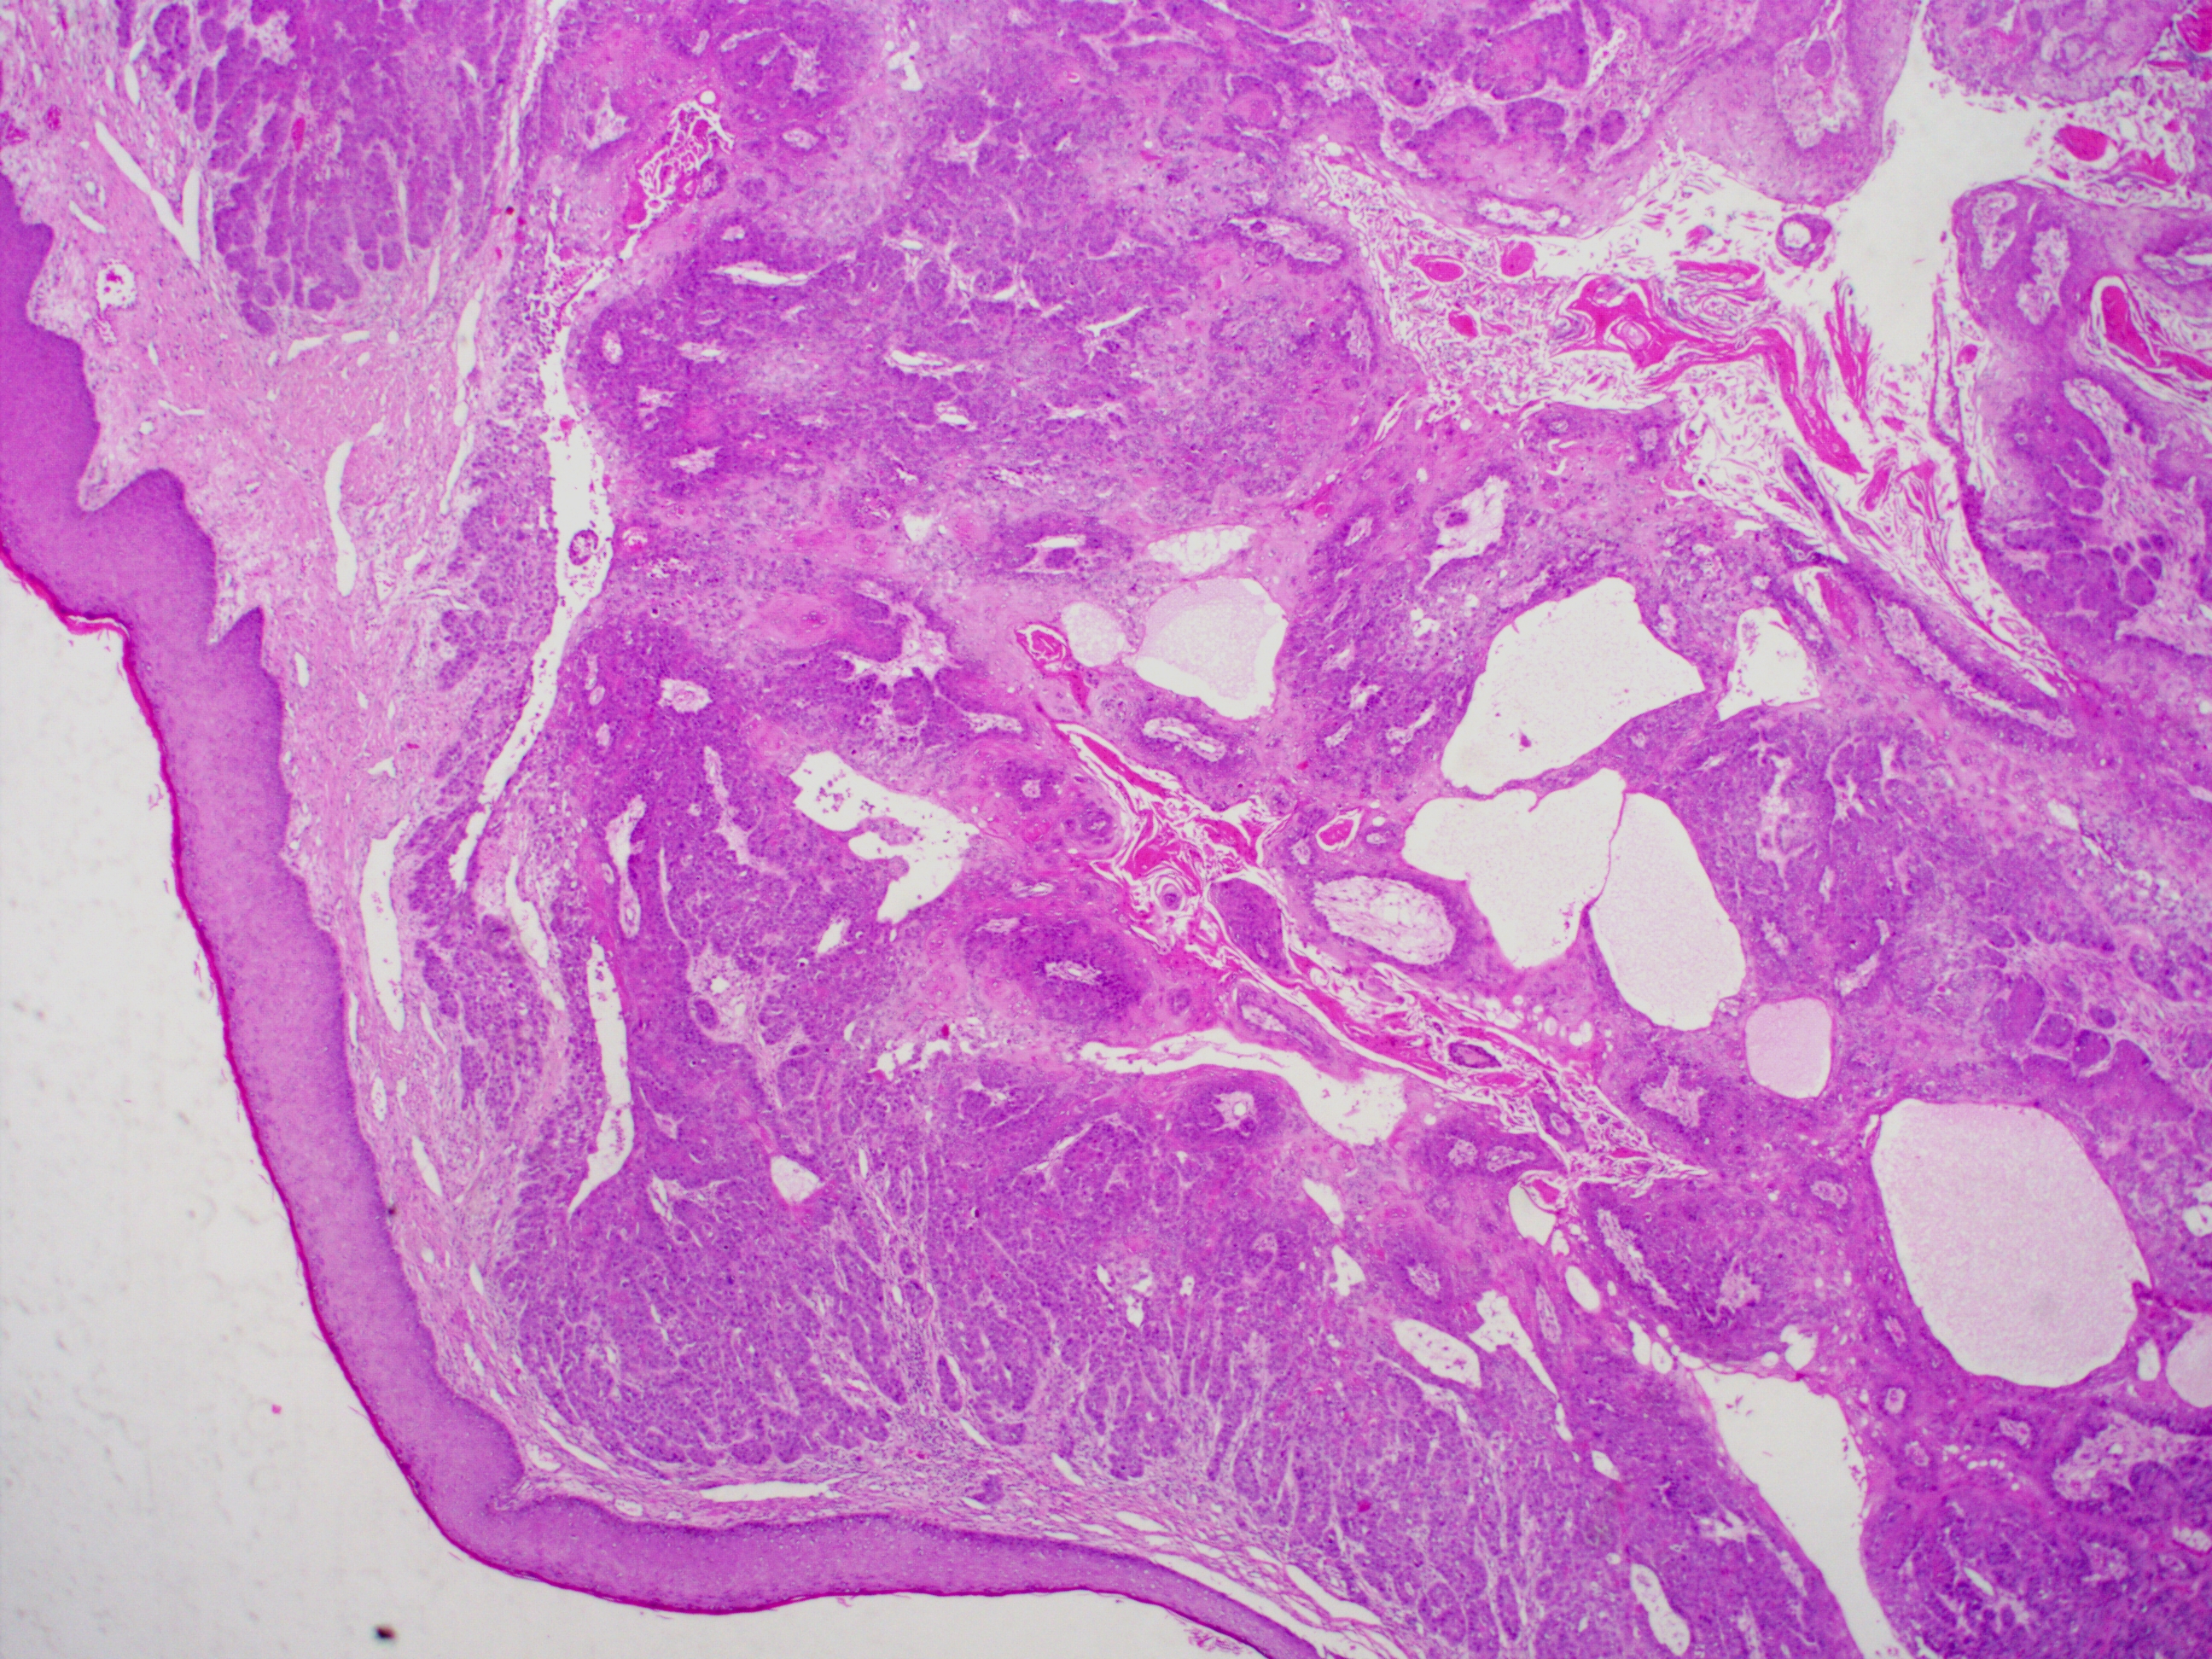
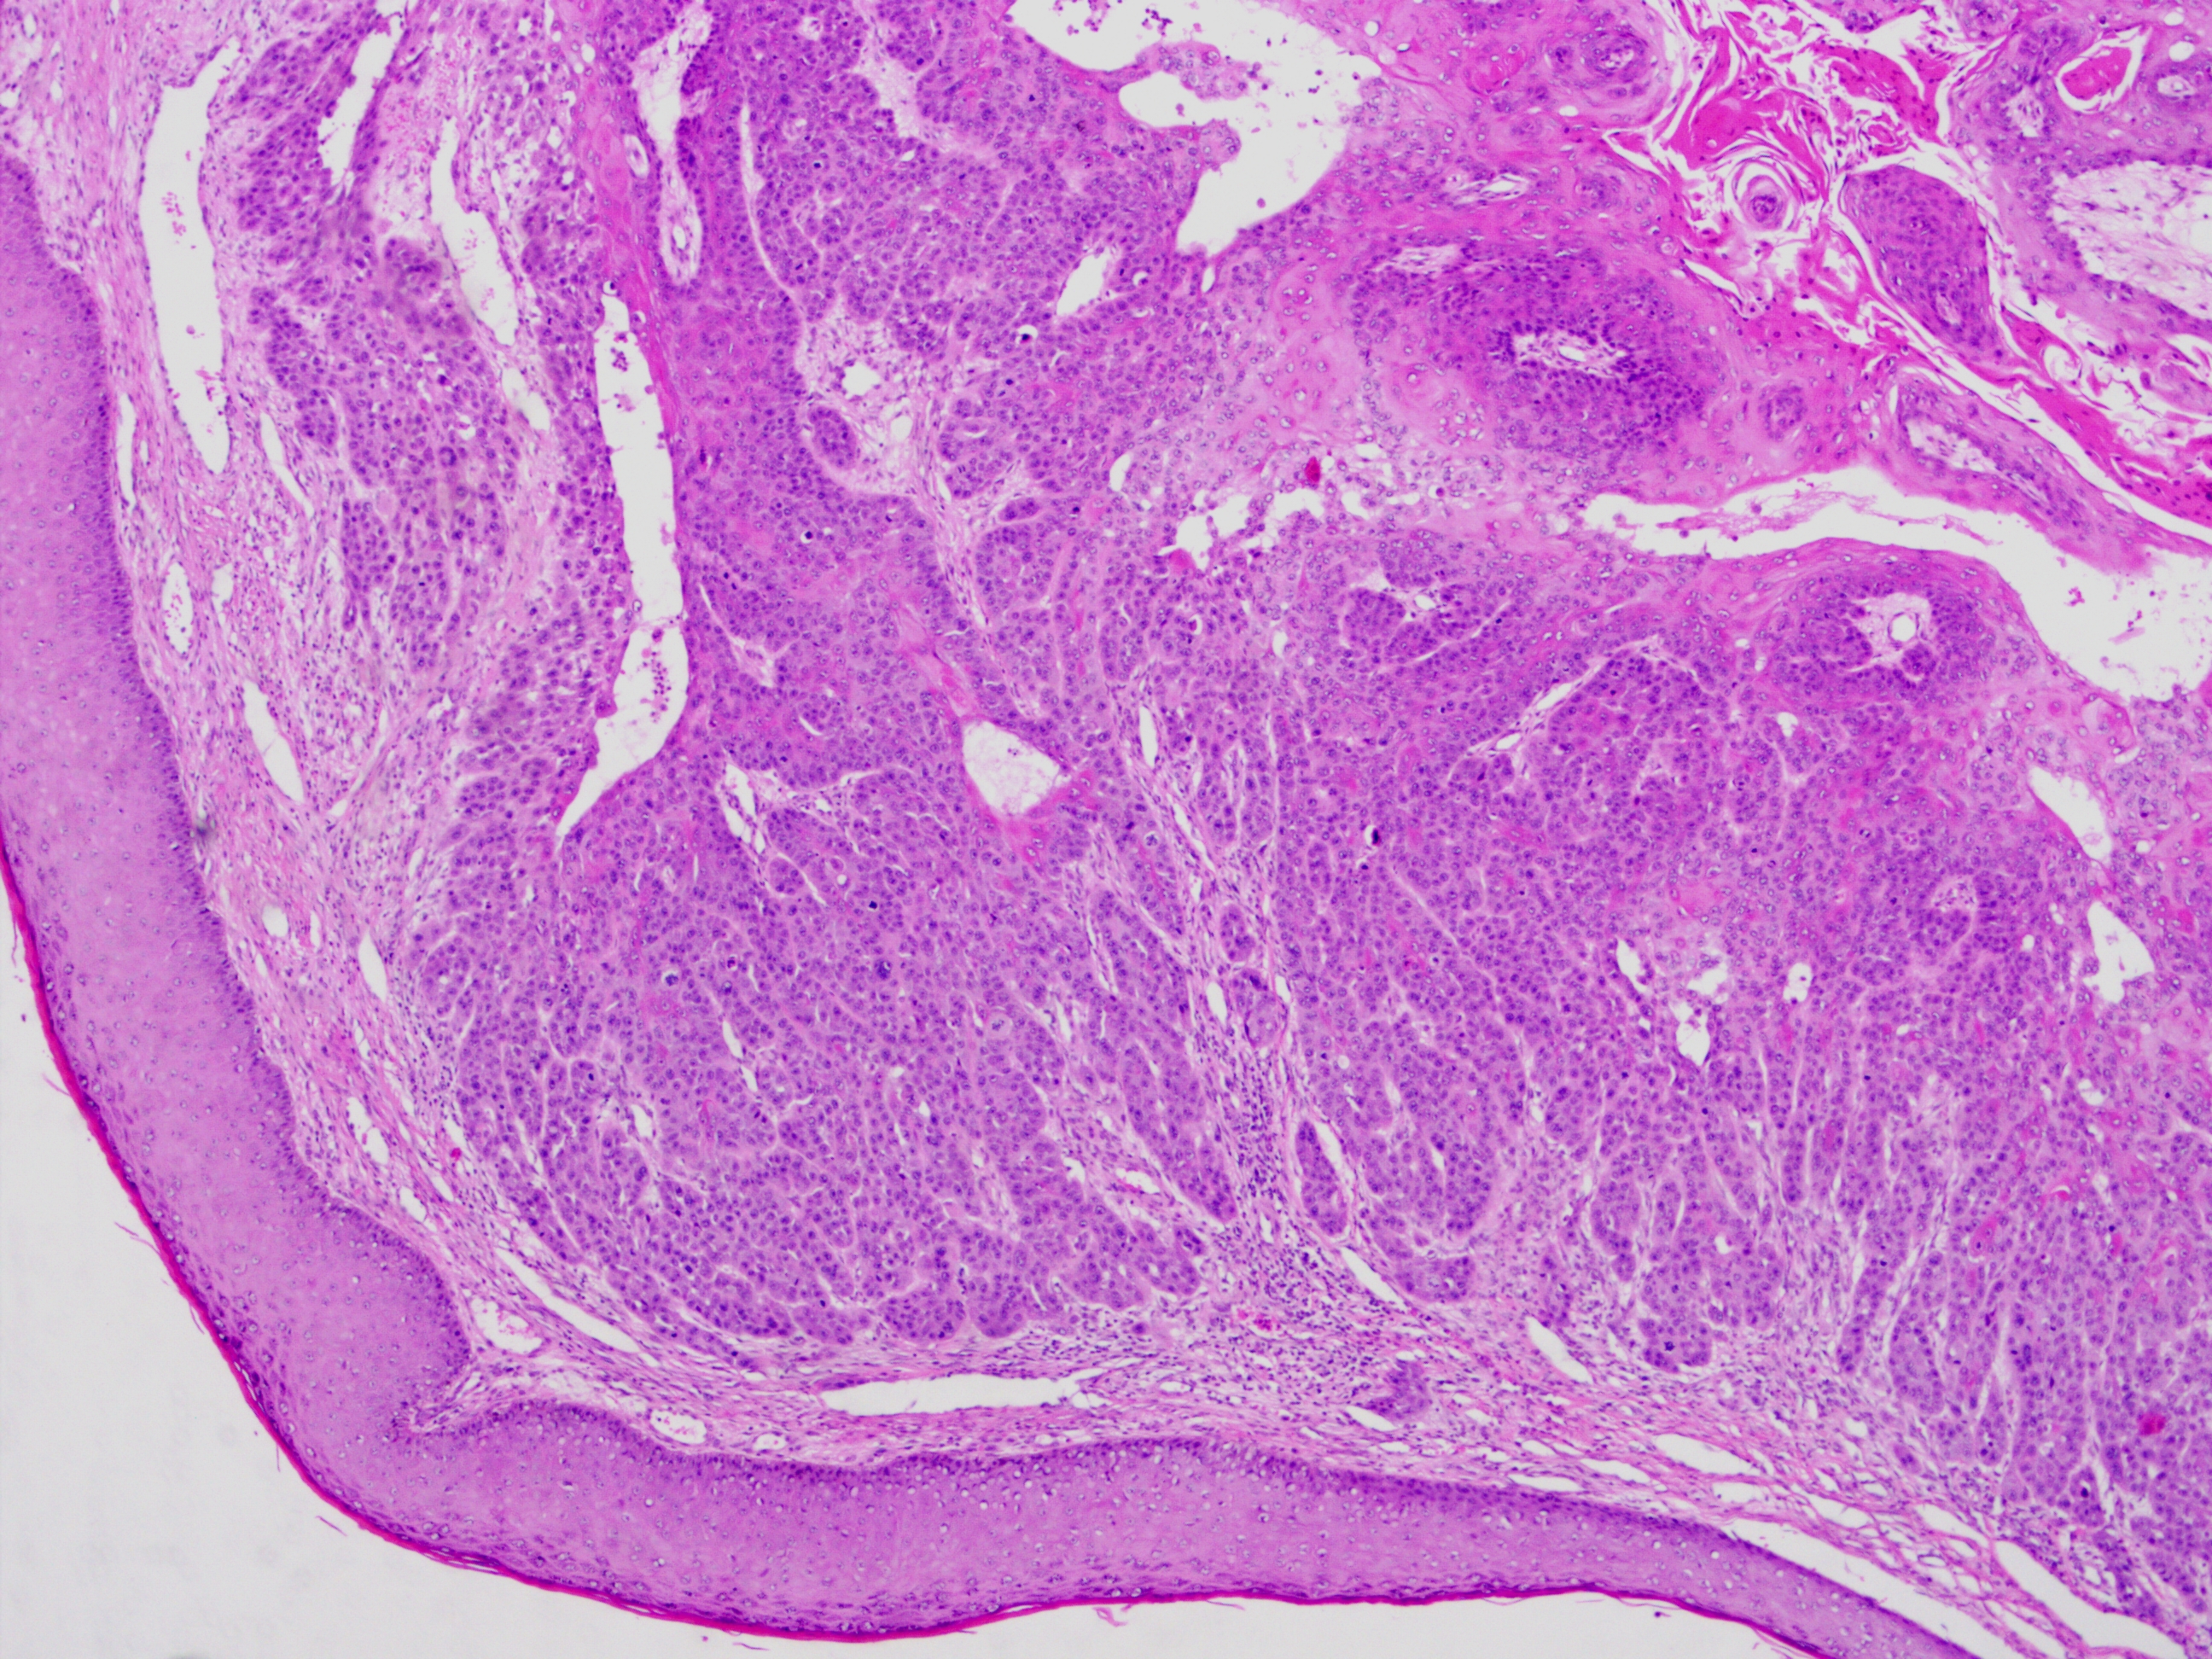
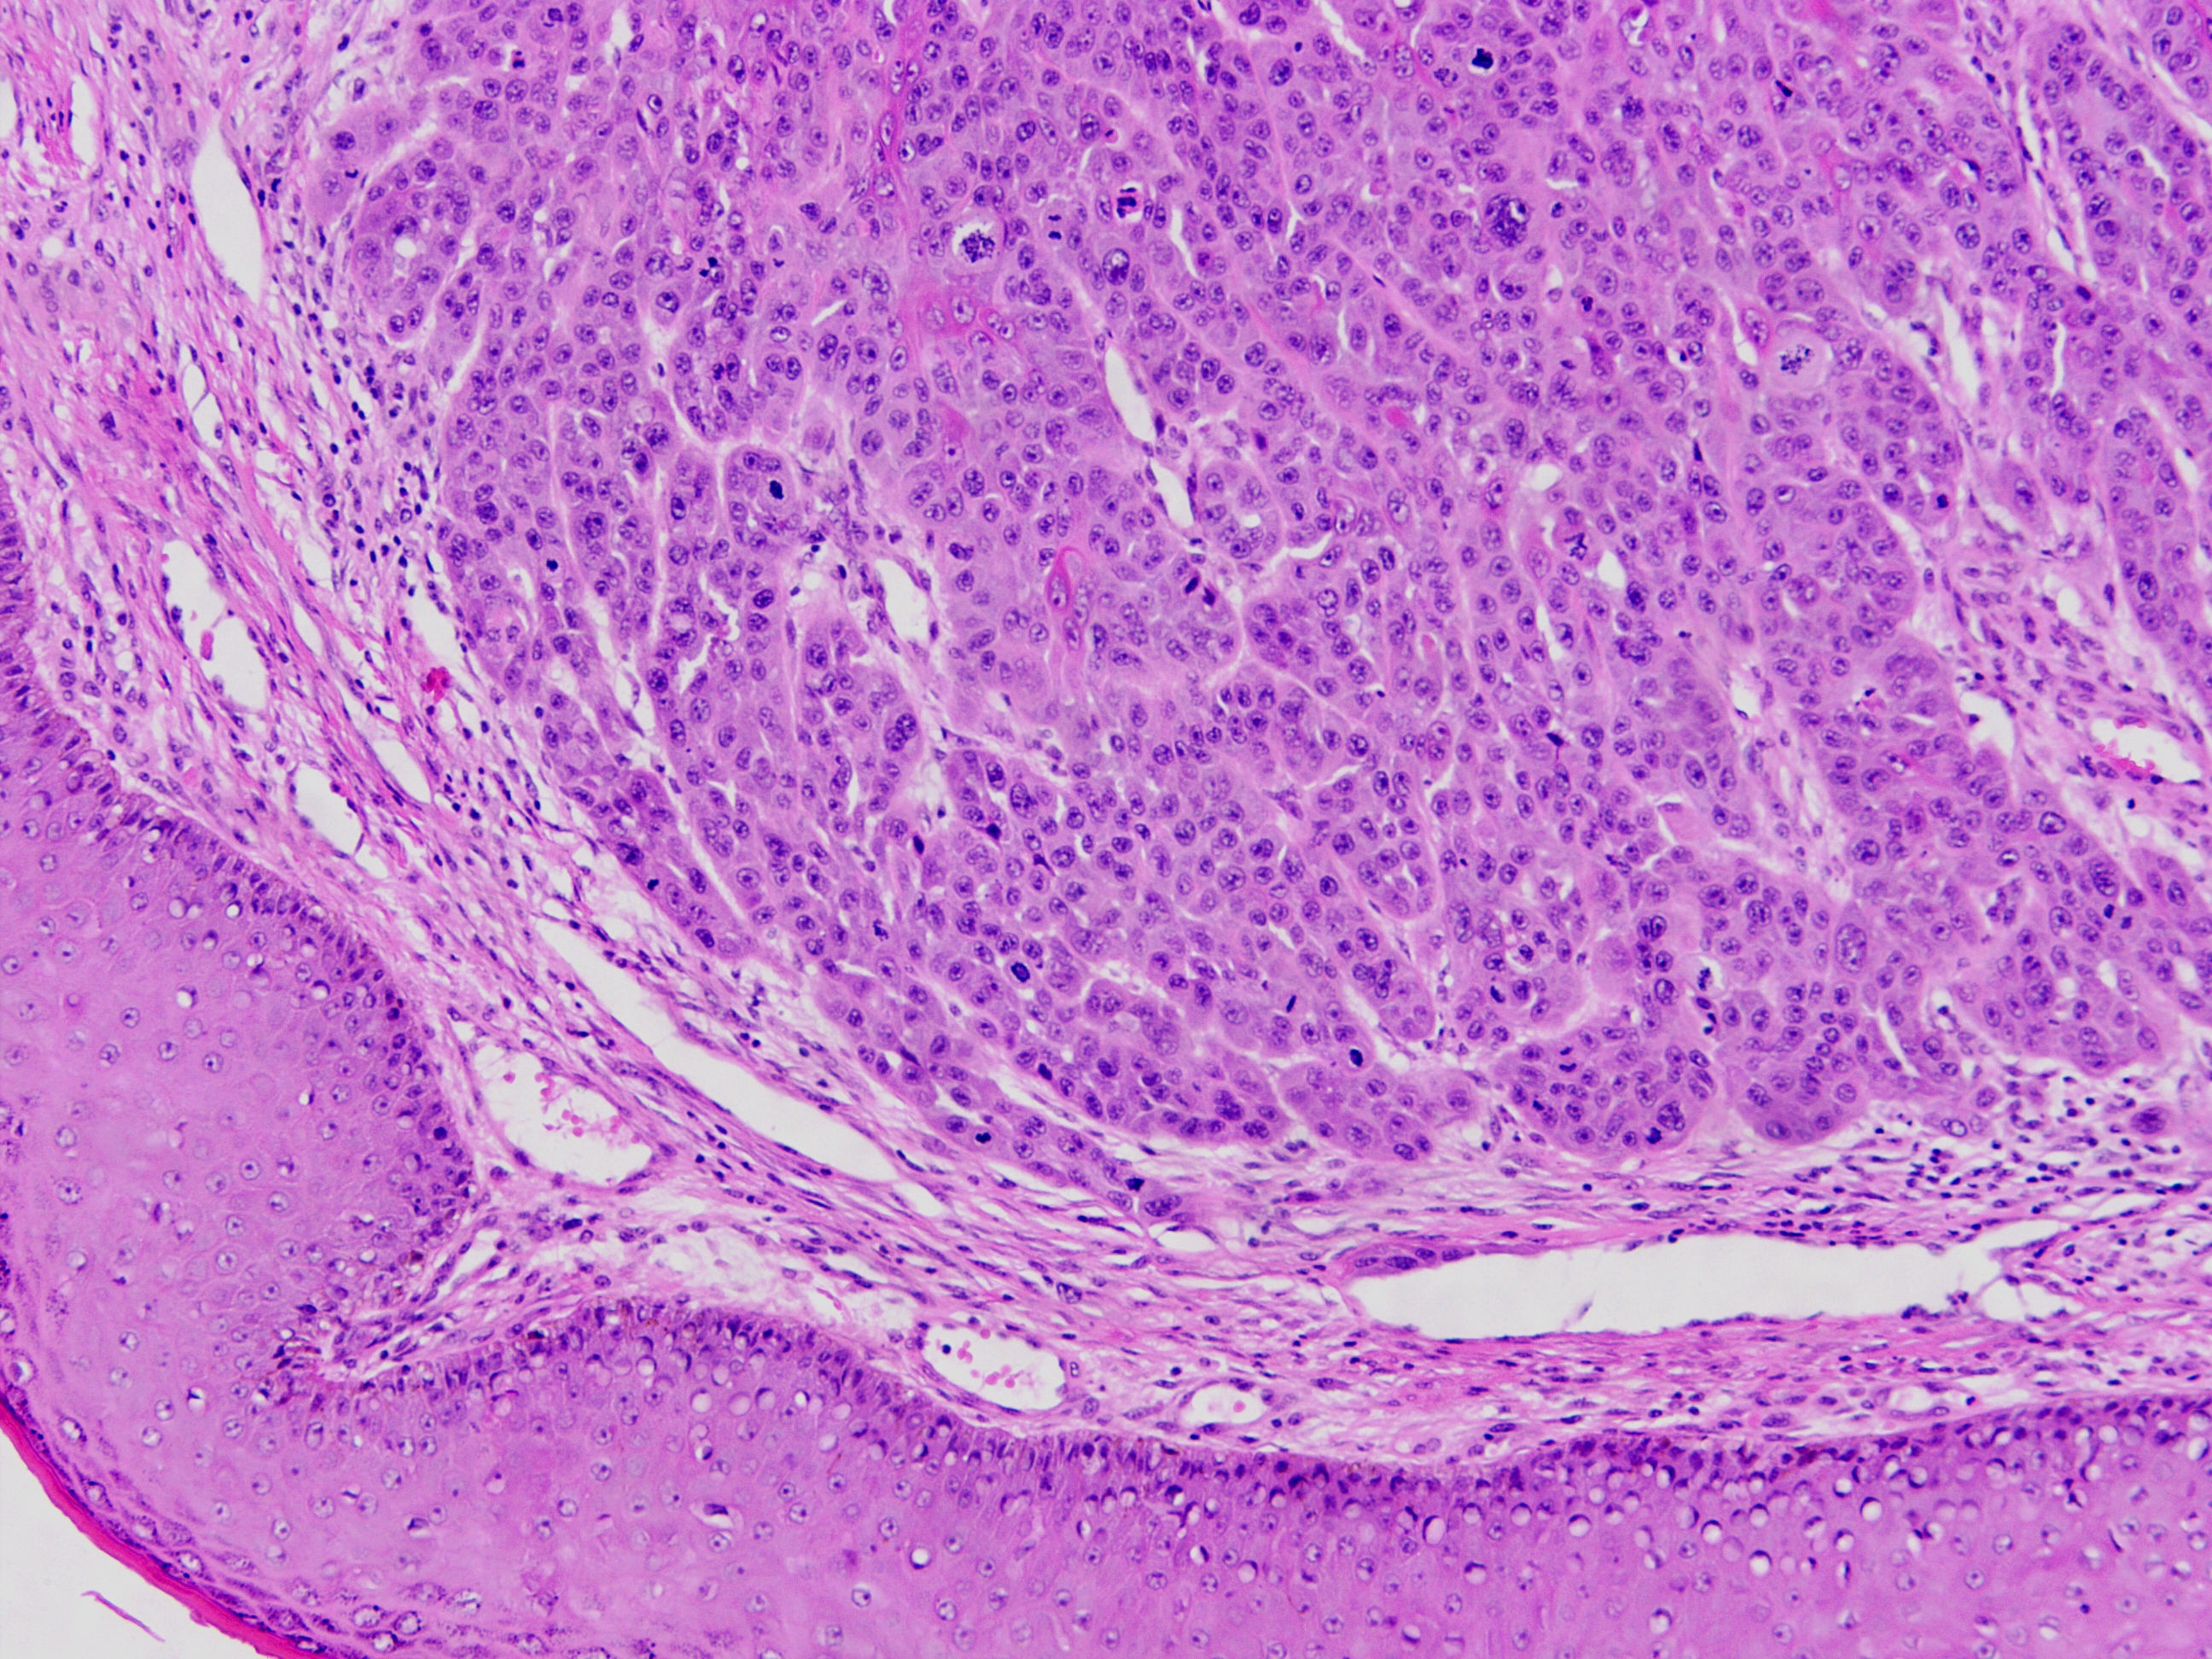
Three microscope photos at total magnifications of 20×, 40× and 100×, in that order: a lesion removed from the tongue, stained with H&E, showing the tumor.
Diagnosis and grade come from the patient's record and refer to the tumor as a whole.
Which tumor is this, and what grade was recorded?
Squamous cell carcinoma (SCC), moderately differentiated.